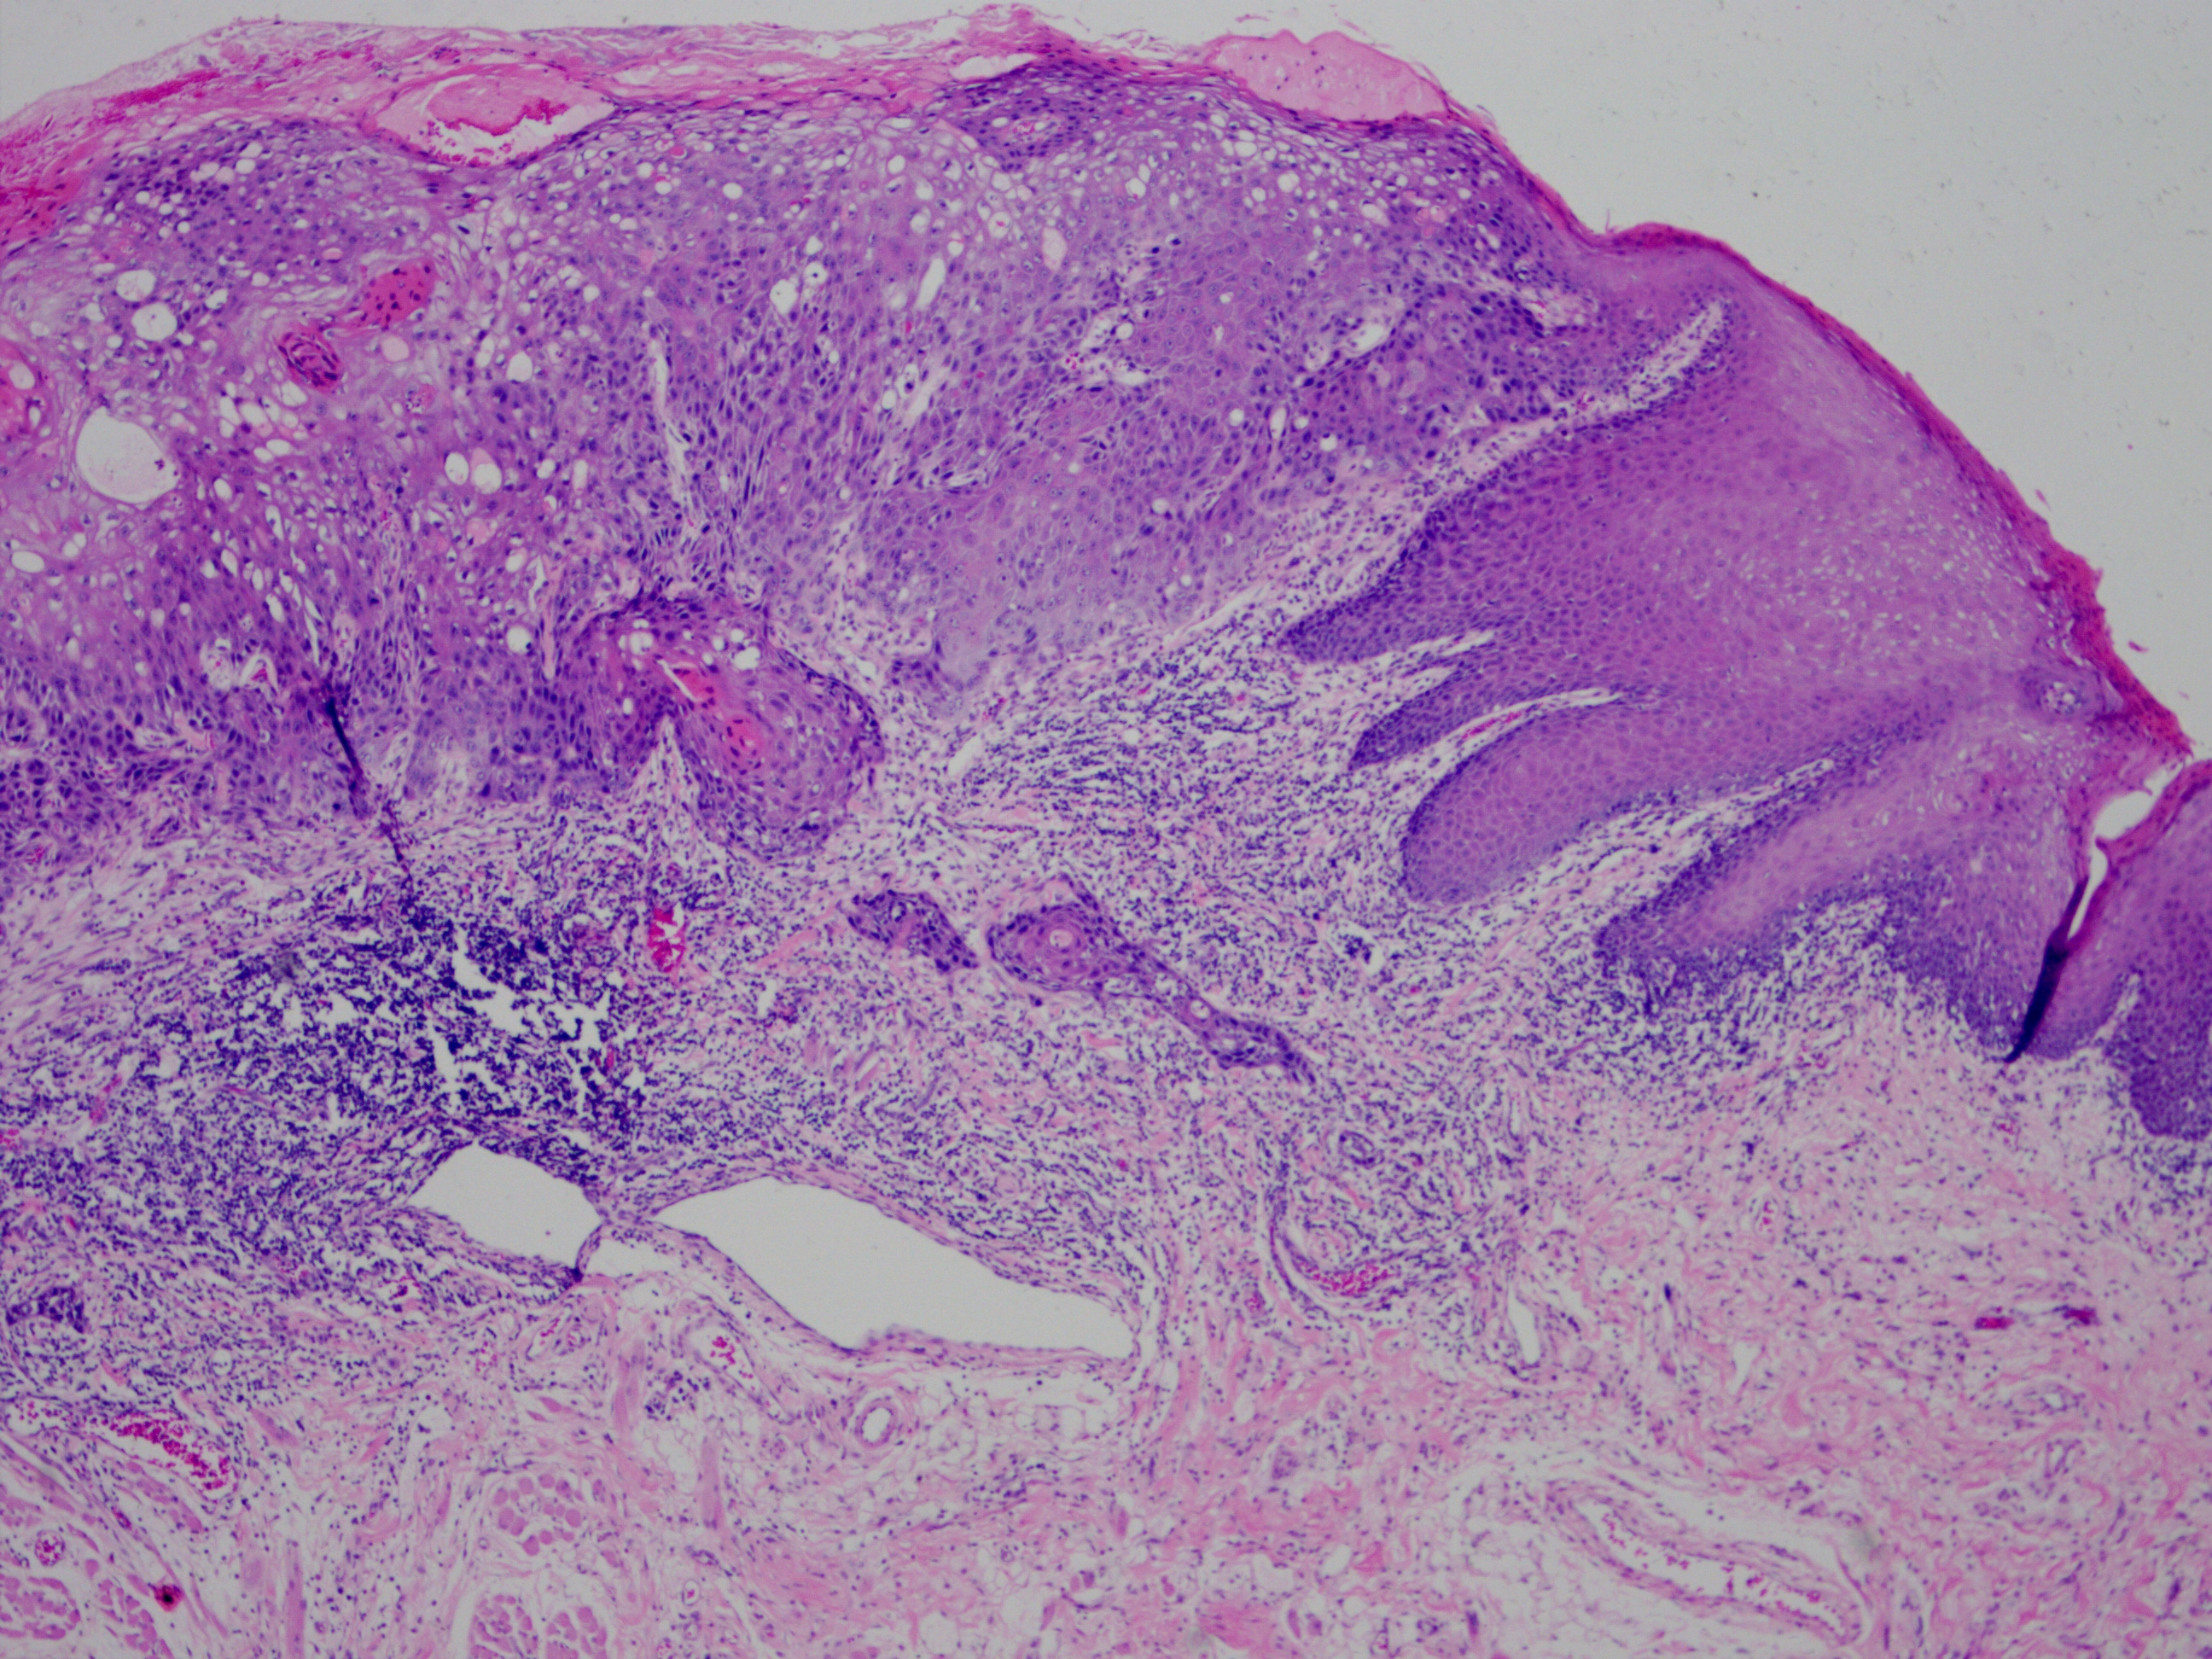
(H&E, total magnification 40×)
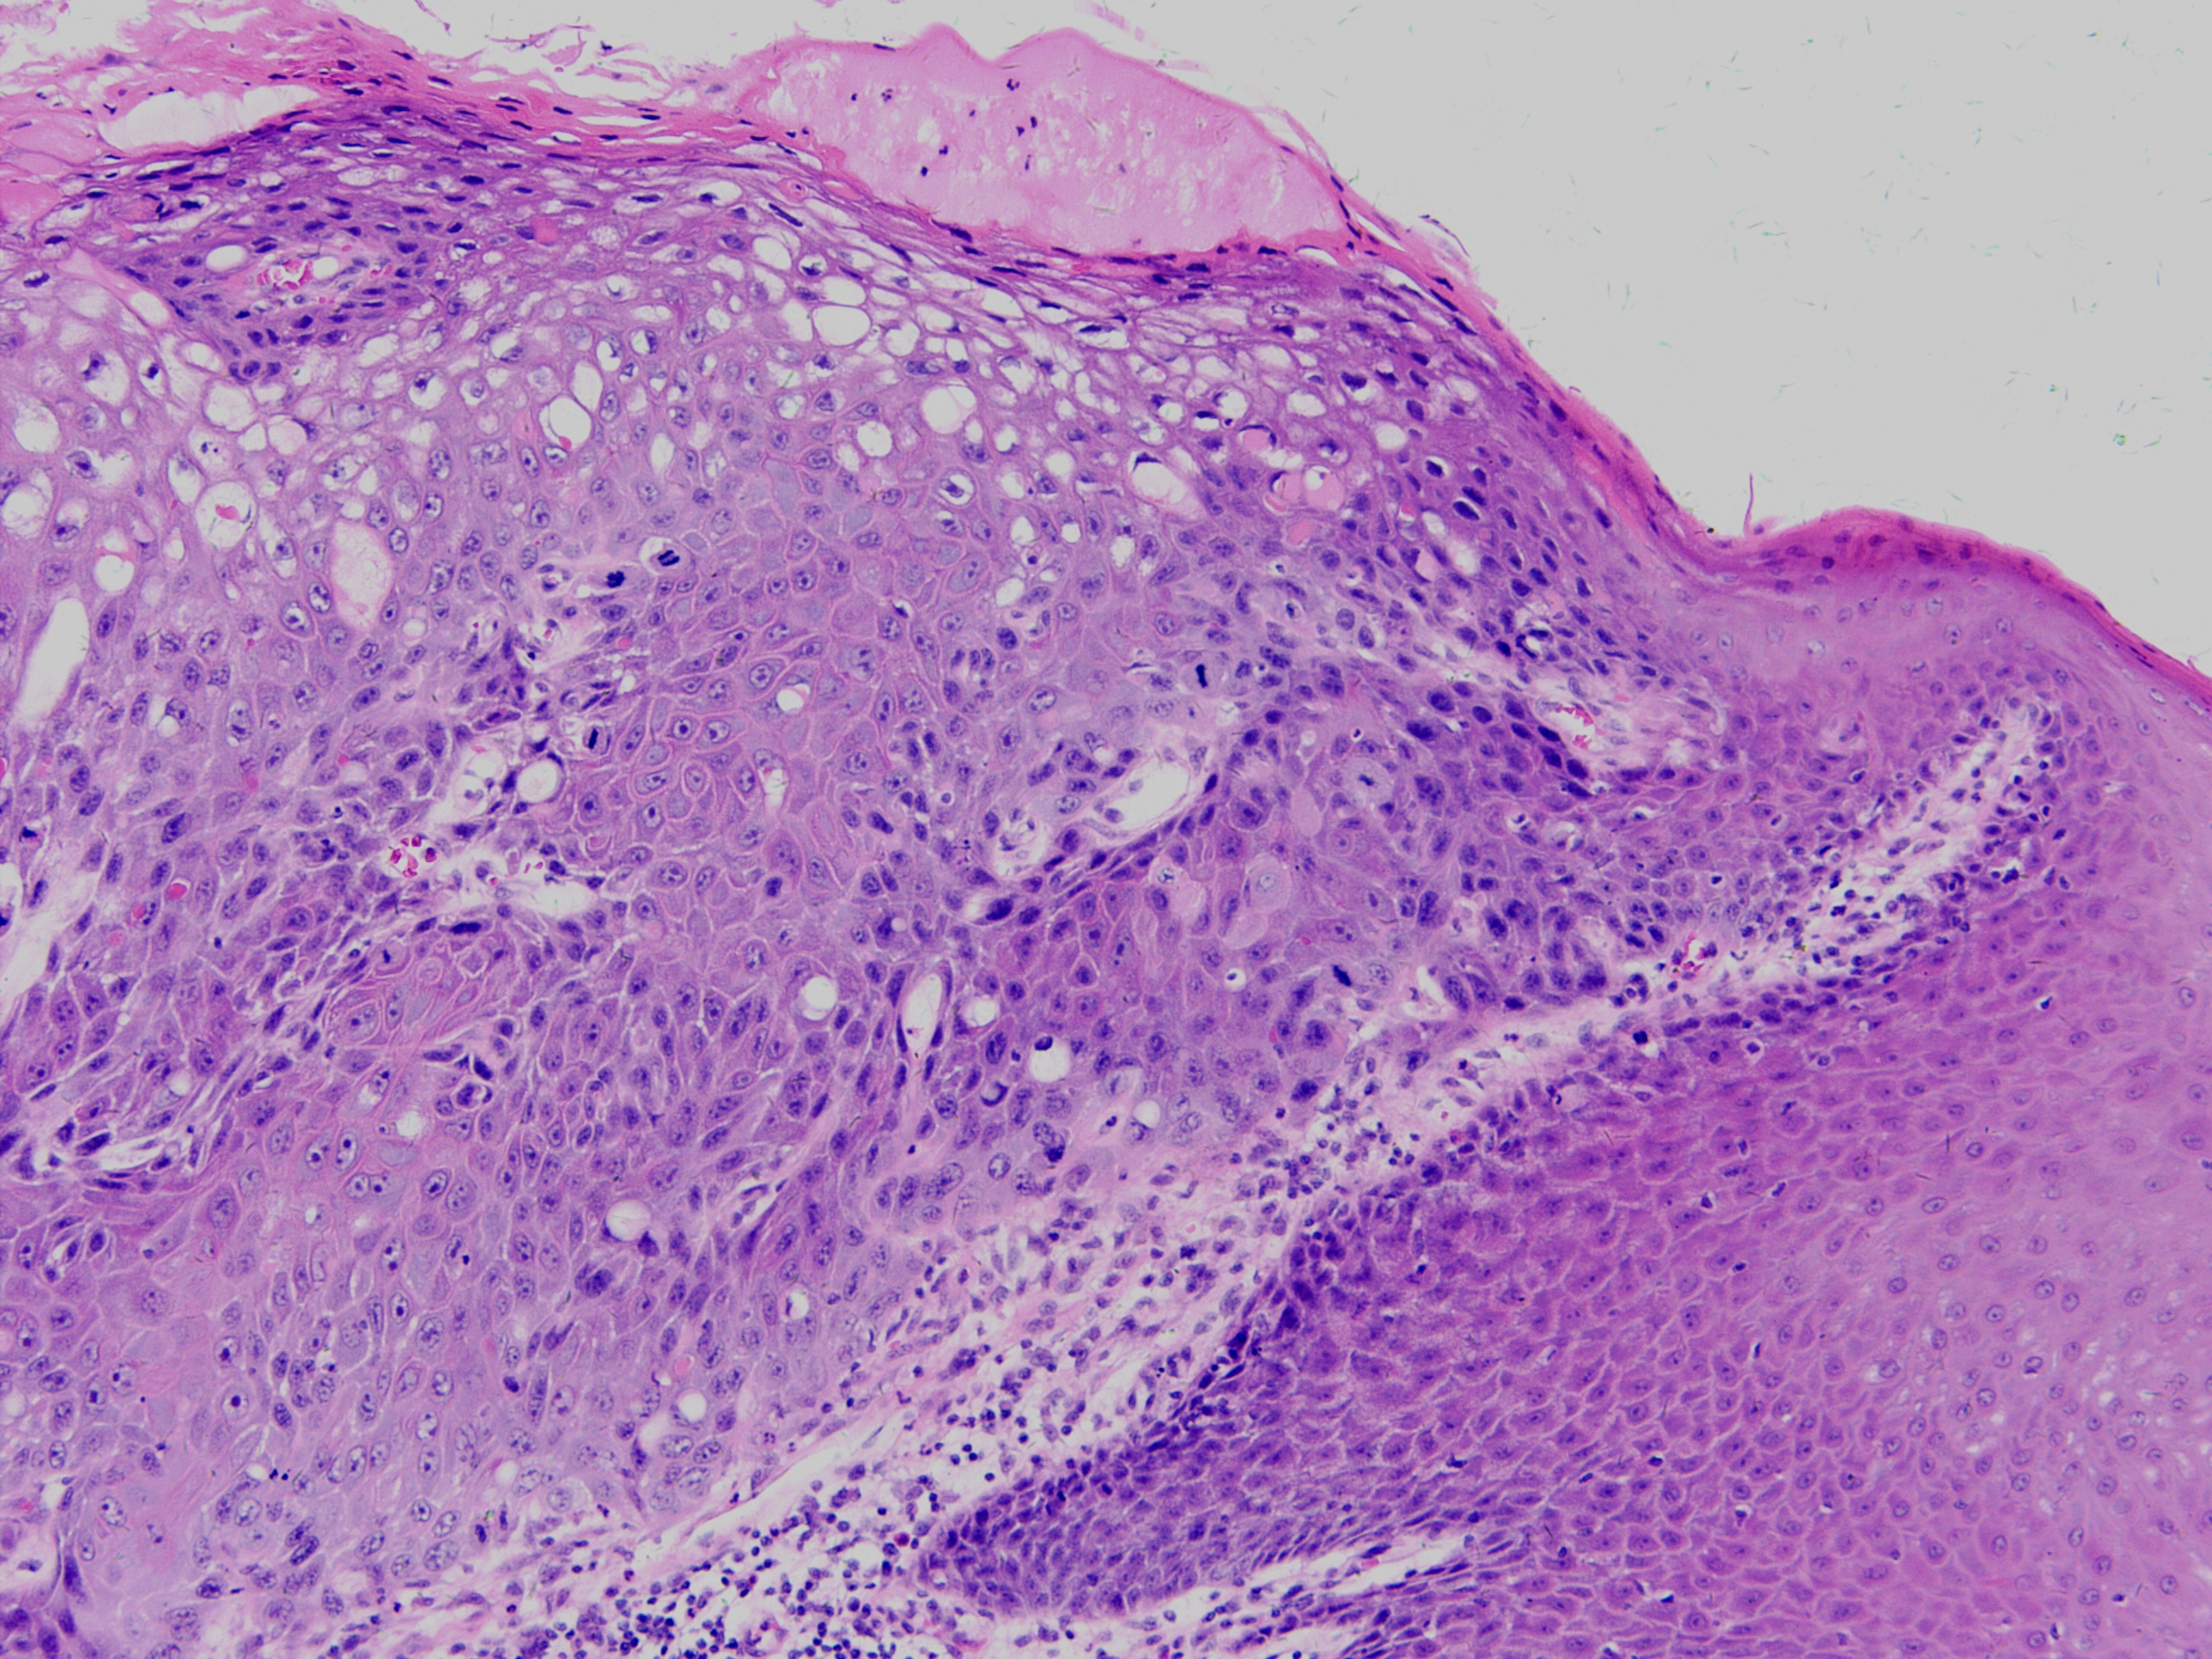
(H&E, total magnification 100×)
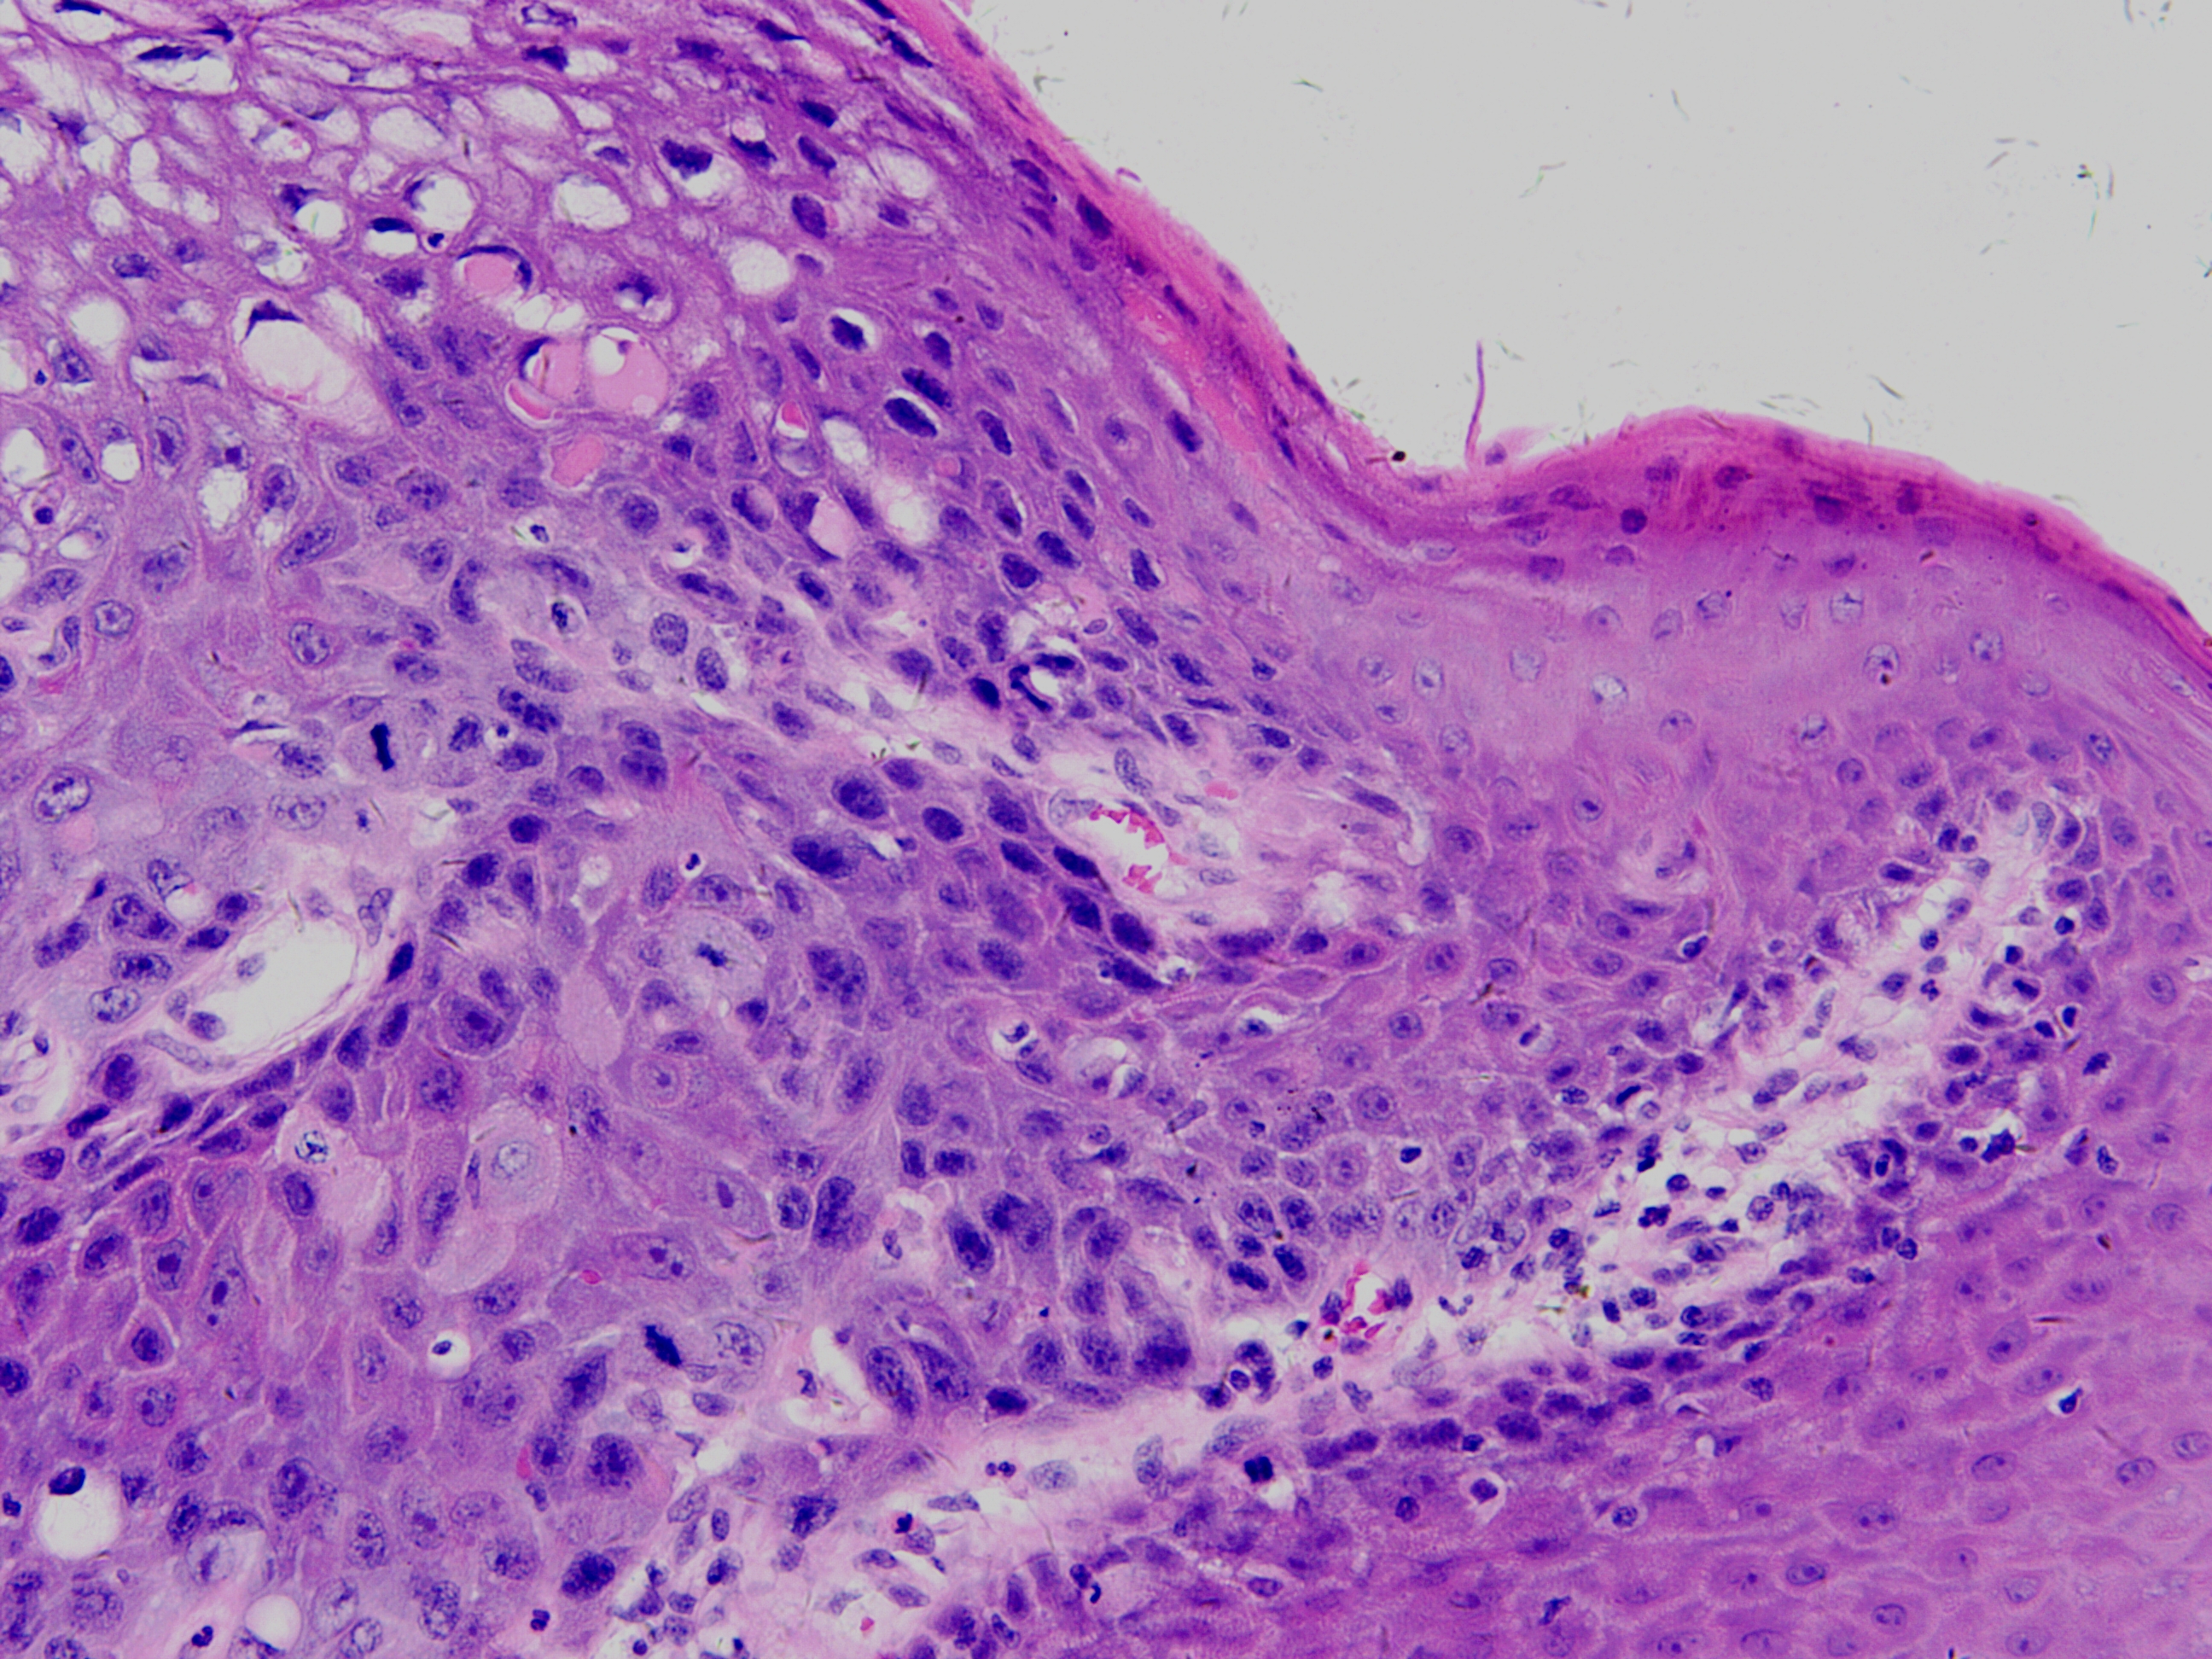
(H&E, total magnification 200×)
Hematoxylin and eosin section from the tongue, with the tumor photographed through the microscope.
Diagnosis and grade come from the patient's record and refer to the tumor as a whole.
Diagnosis: squamous cell carcinoma
Tumor differentiation: well differentiated